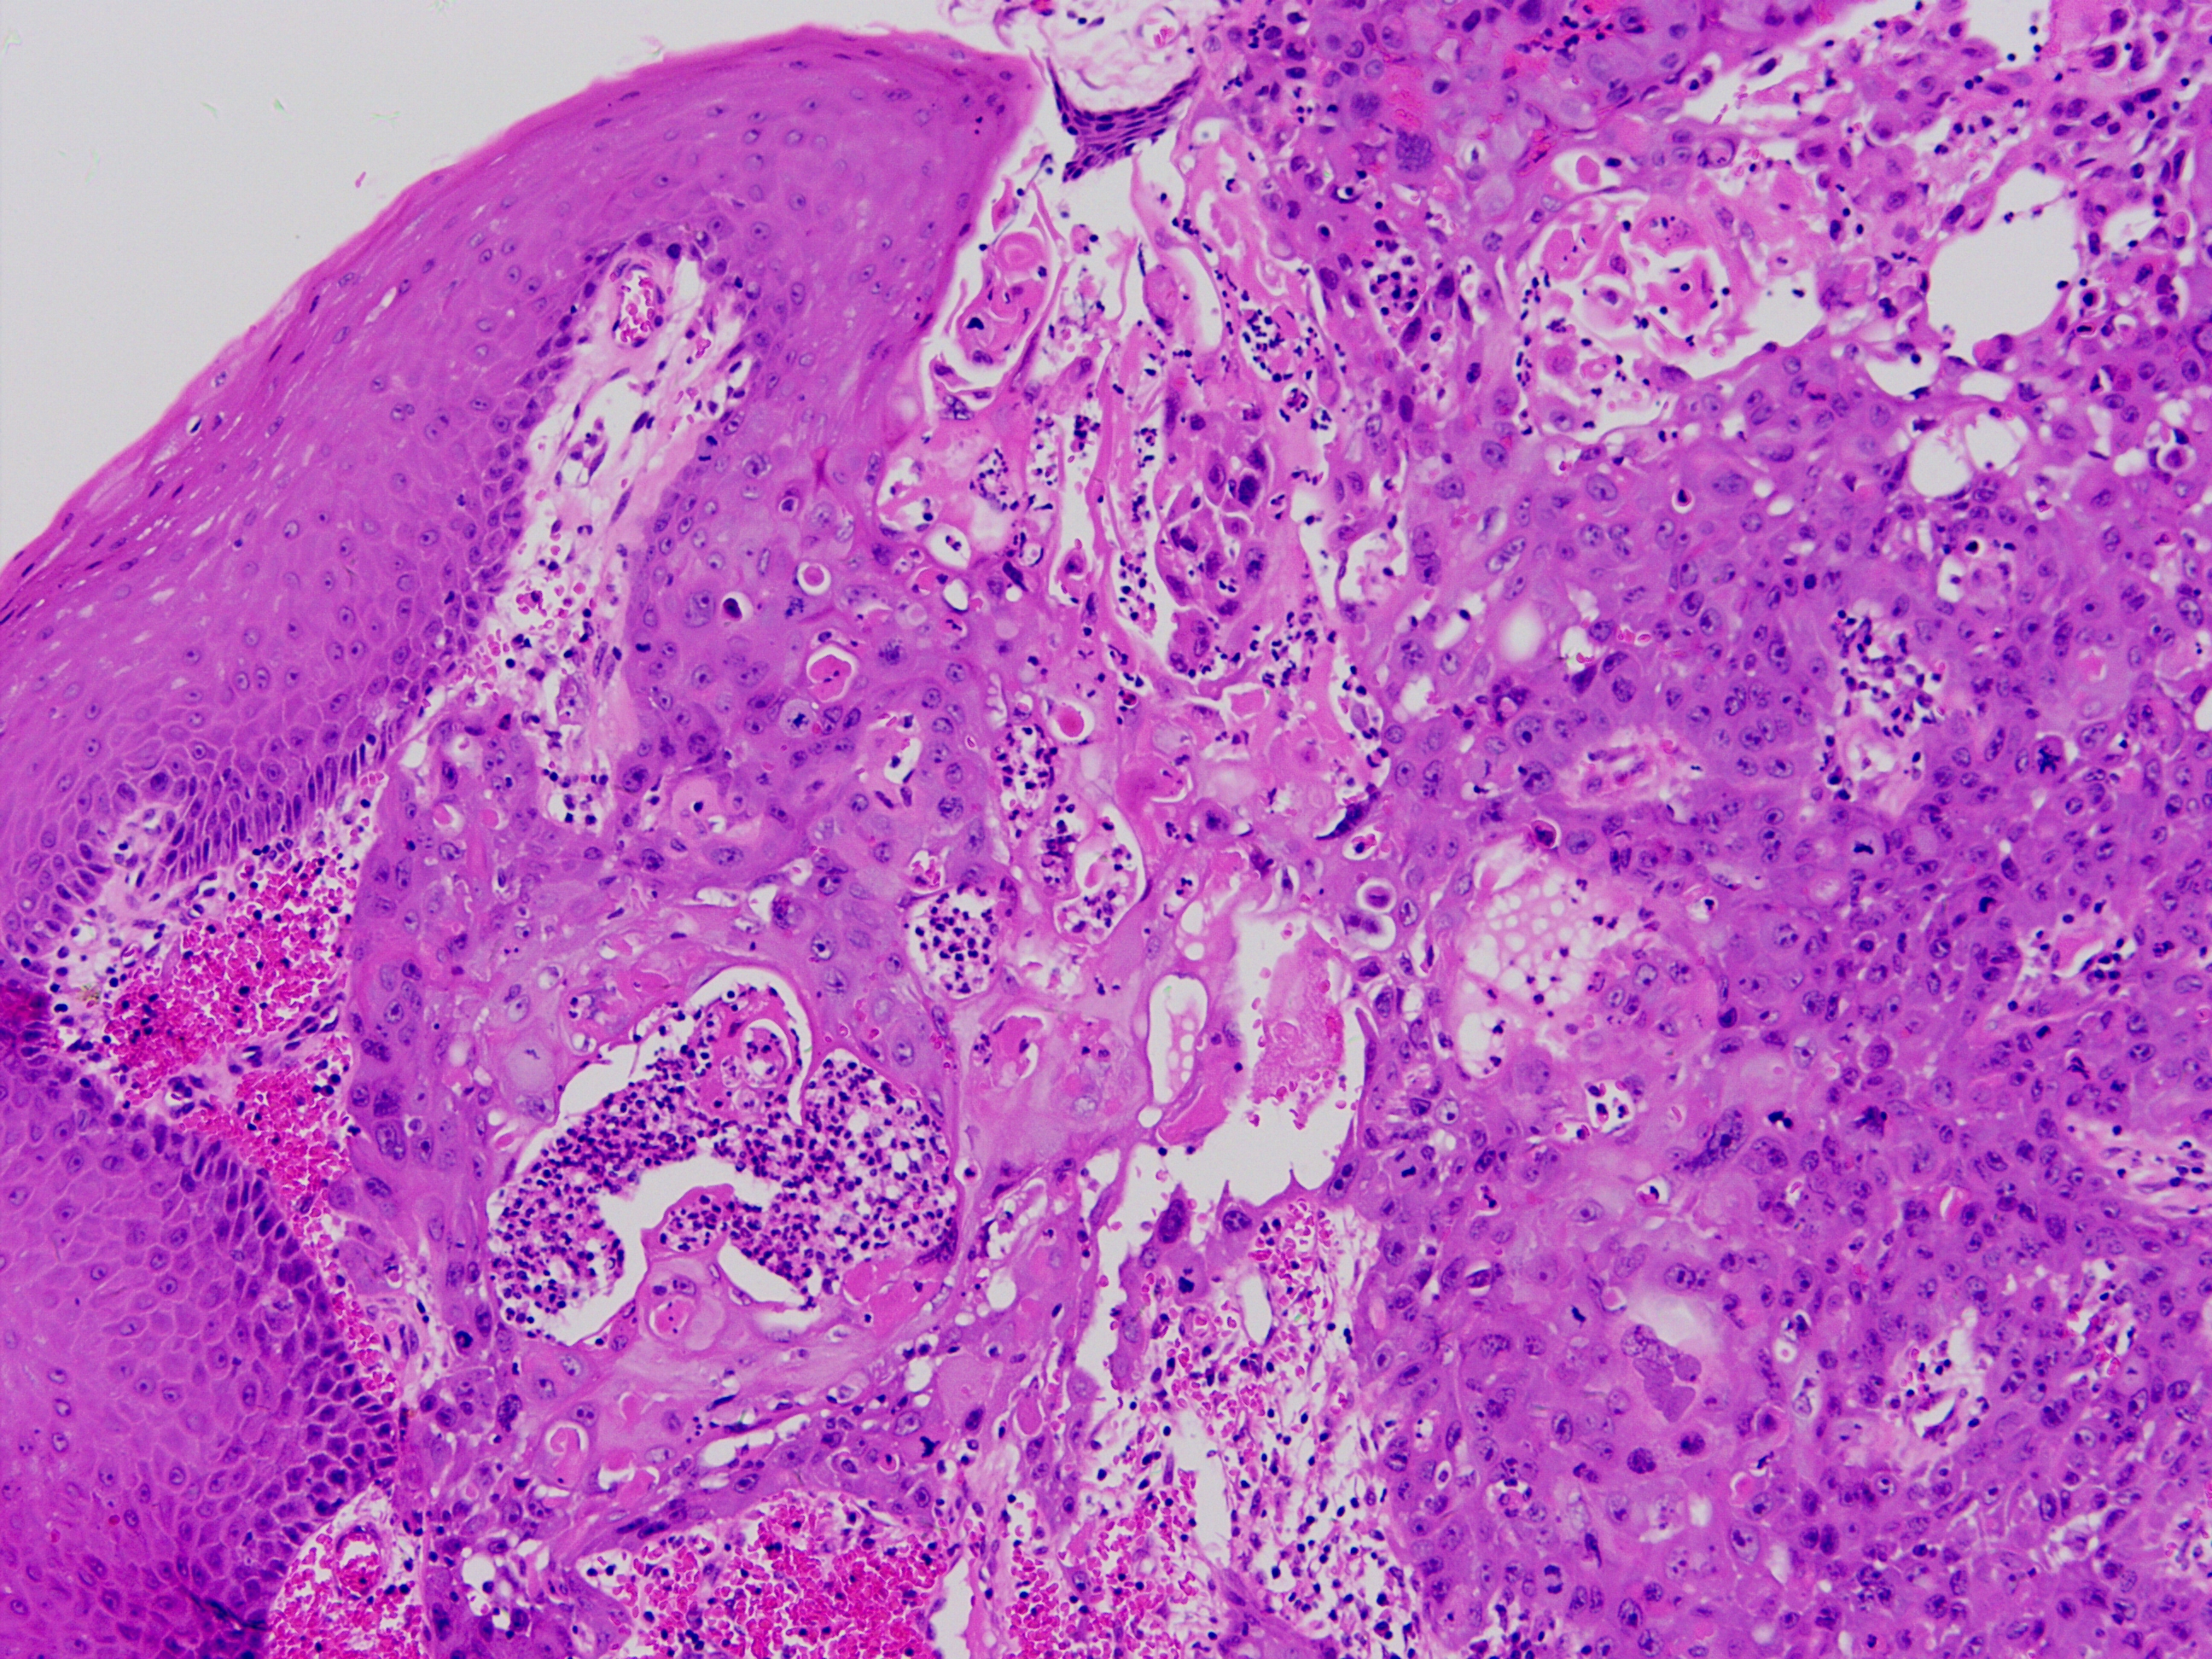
Image 1: H&E stain, ×100.
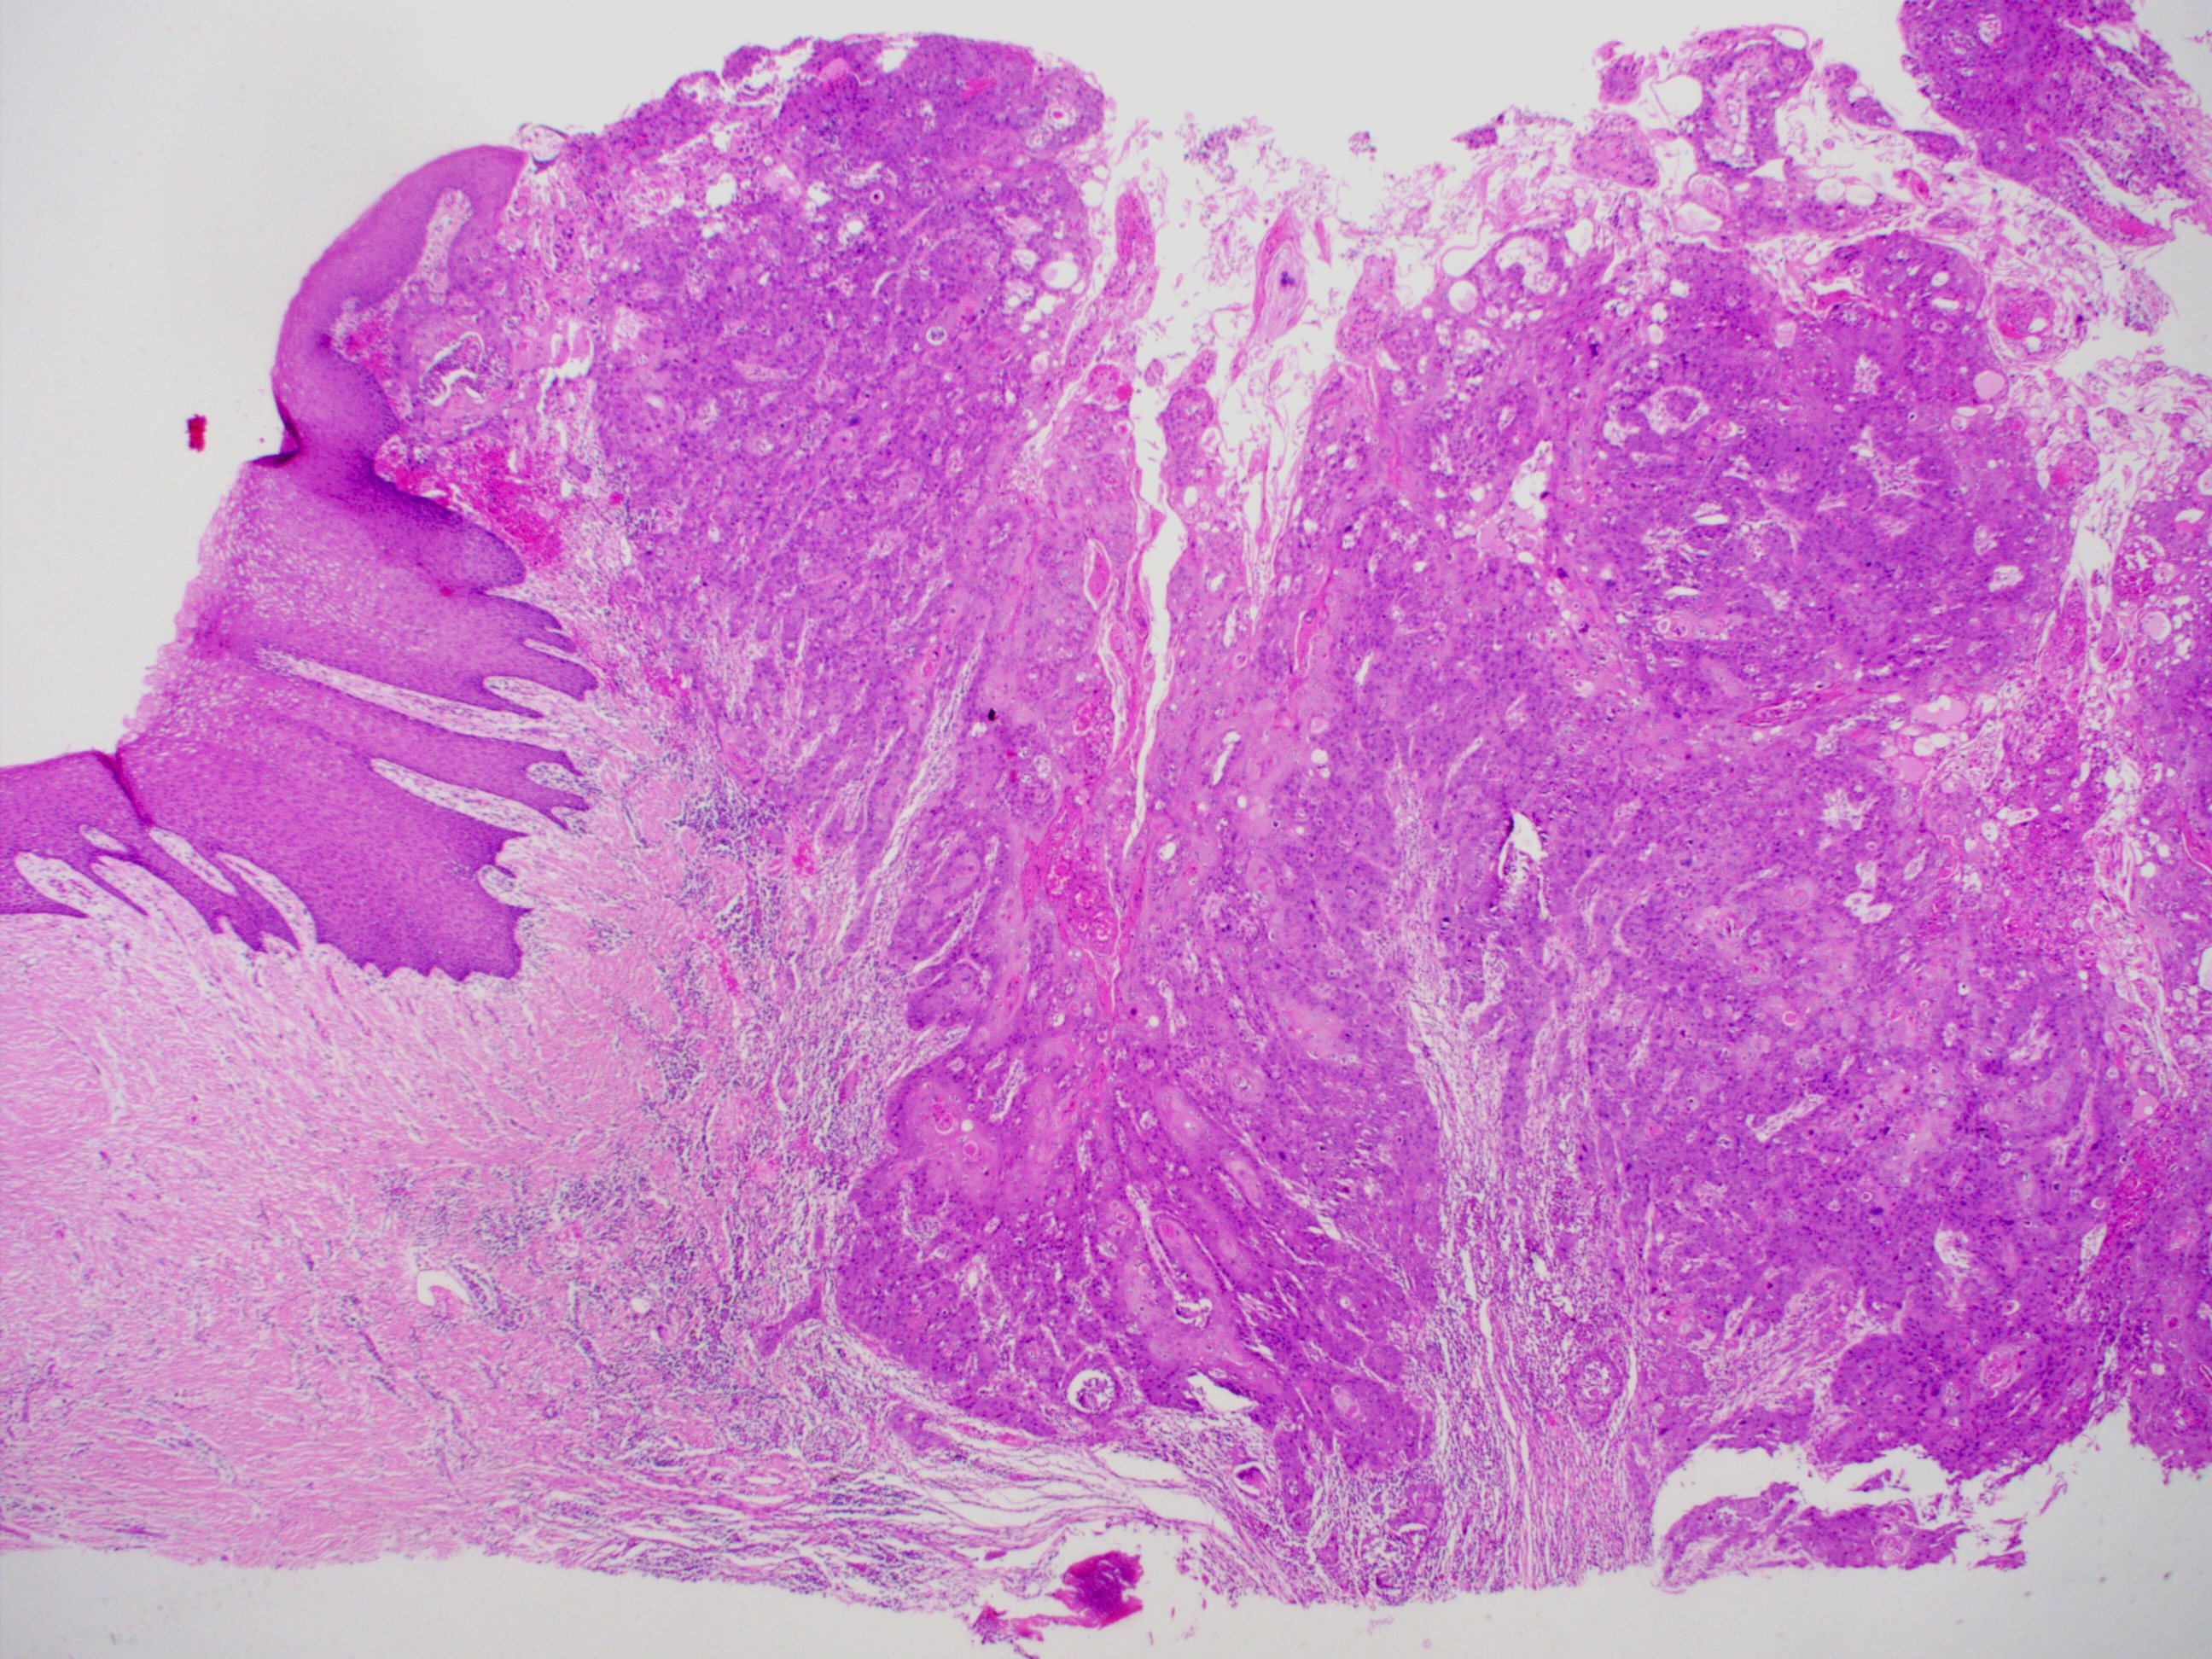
Image 2: H&E stain, ×20.
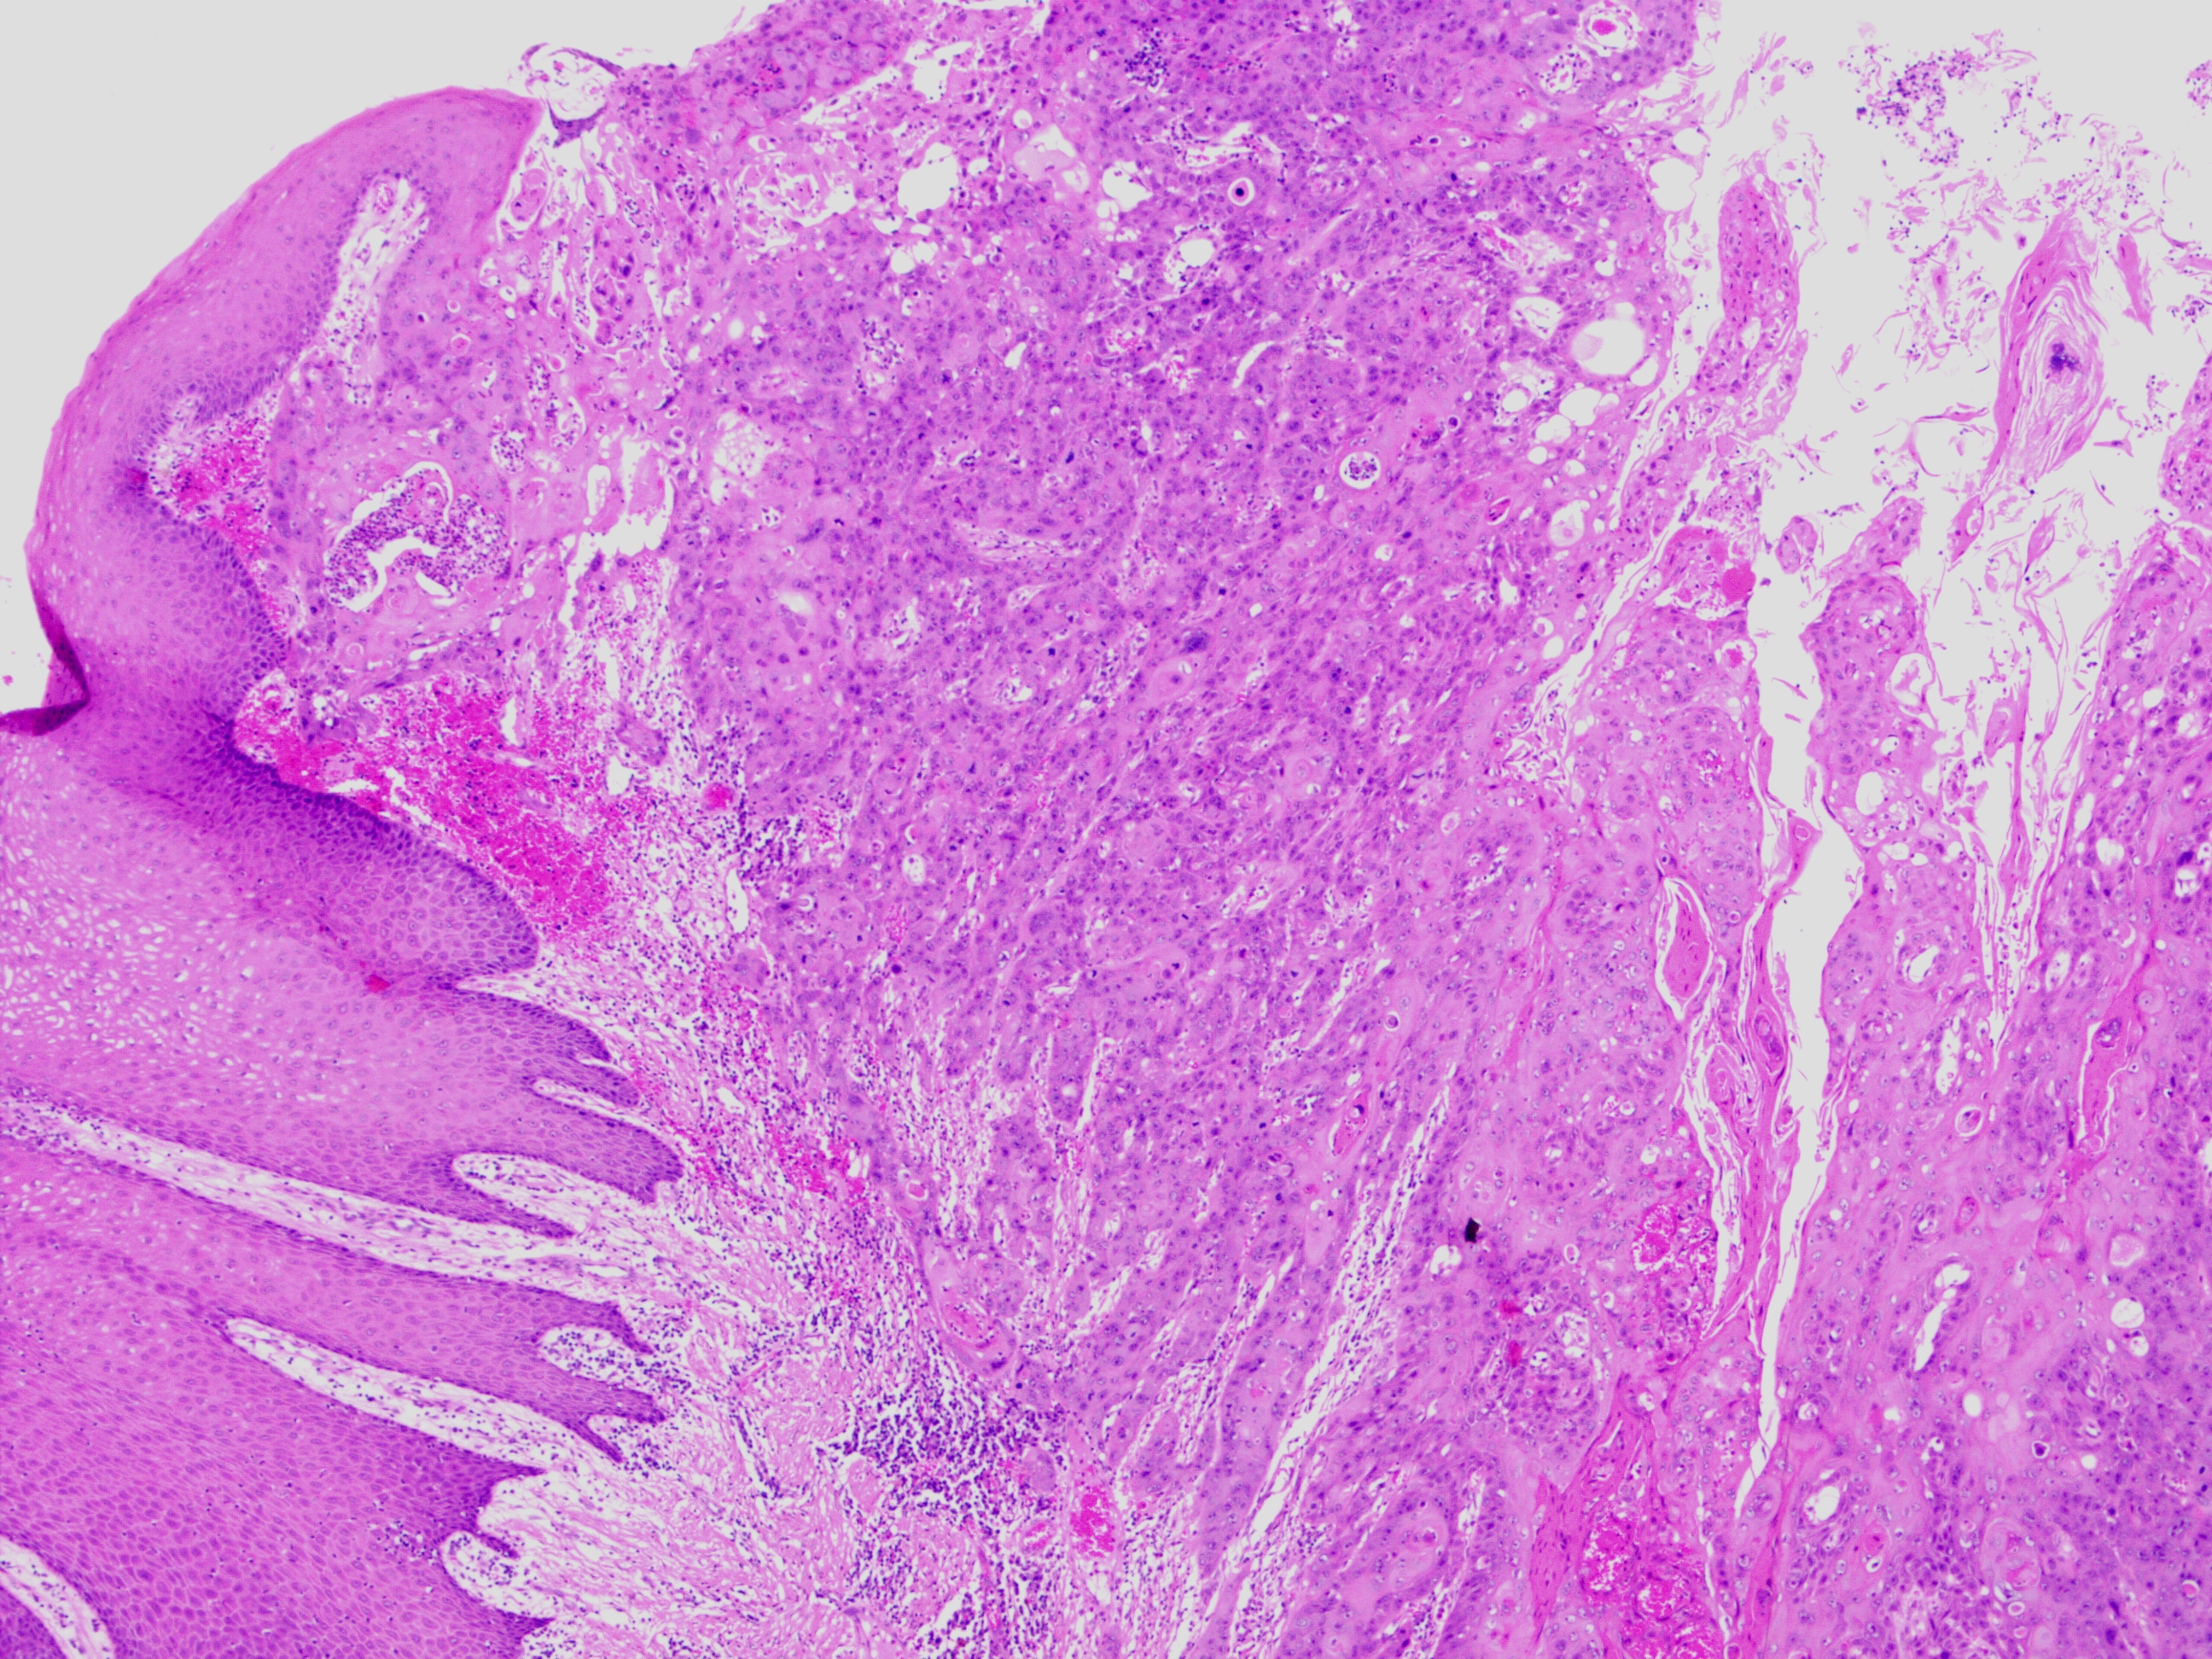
Image 3: H&E stain, ×40.
Hematoxylin and eosin section from the gingiva or jaw, with the tumor photographed through the microscope.
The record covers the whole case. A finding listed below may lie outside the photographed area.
Diagnosis: squamous cell carcinoma
Histologic grade: moderately differentiated
Perineural invasion: recorded
Intravascular tumor emboli: not recorded
Metastasis to head and neck lymph nodes: not recorded
Surgical margin: negative